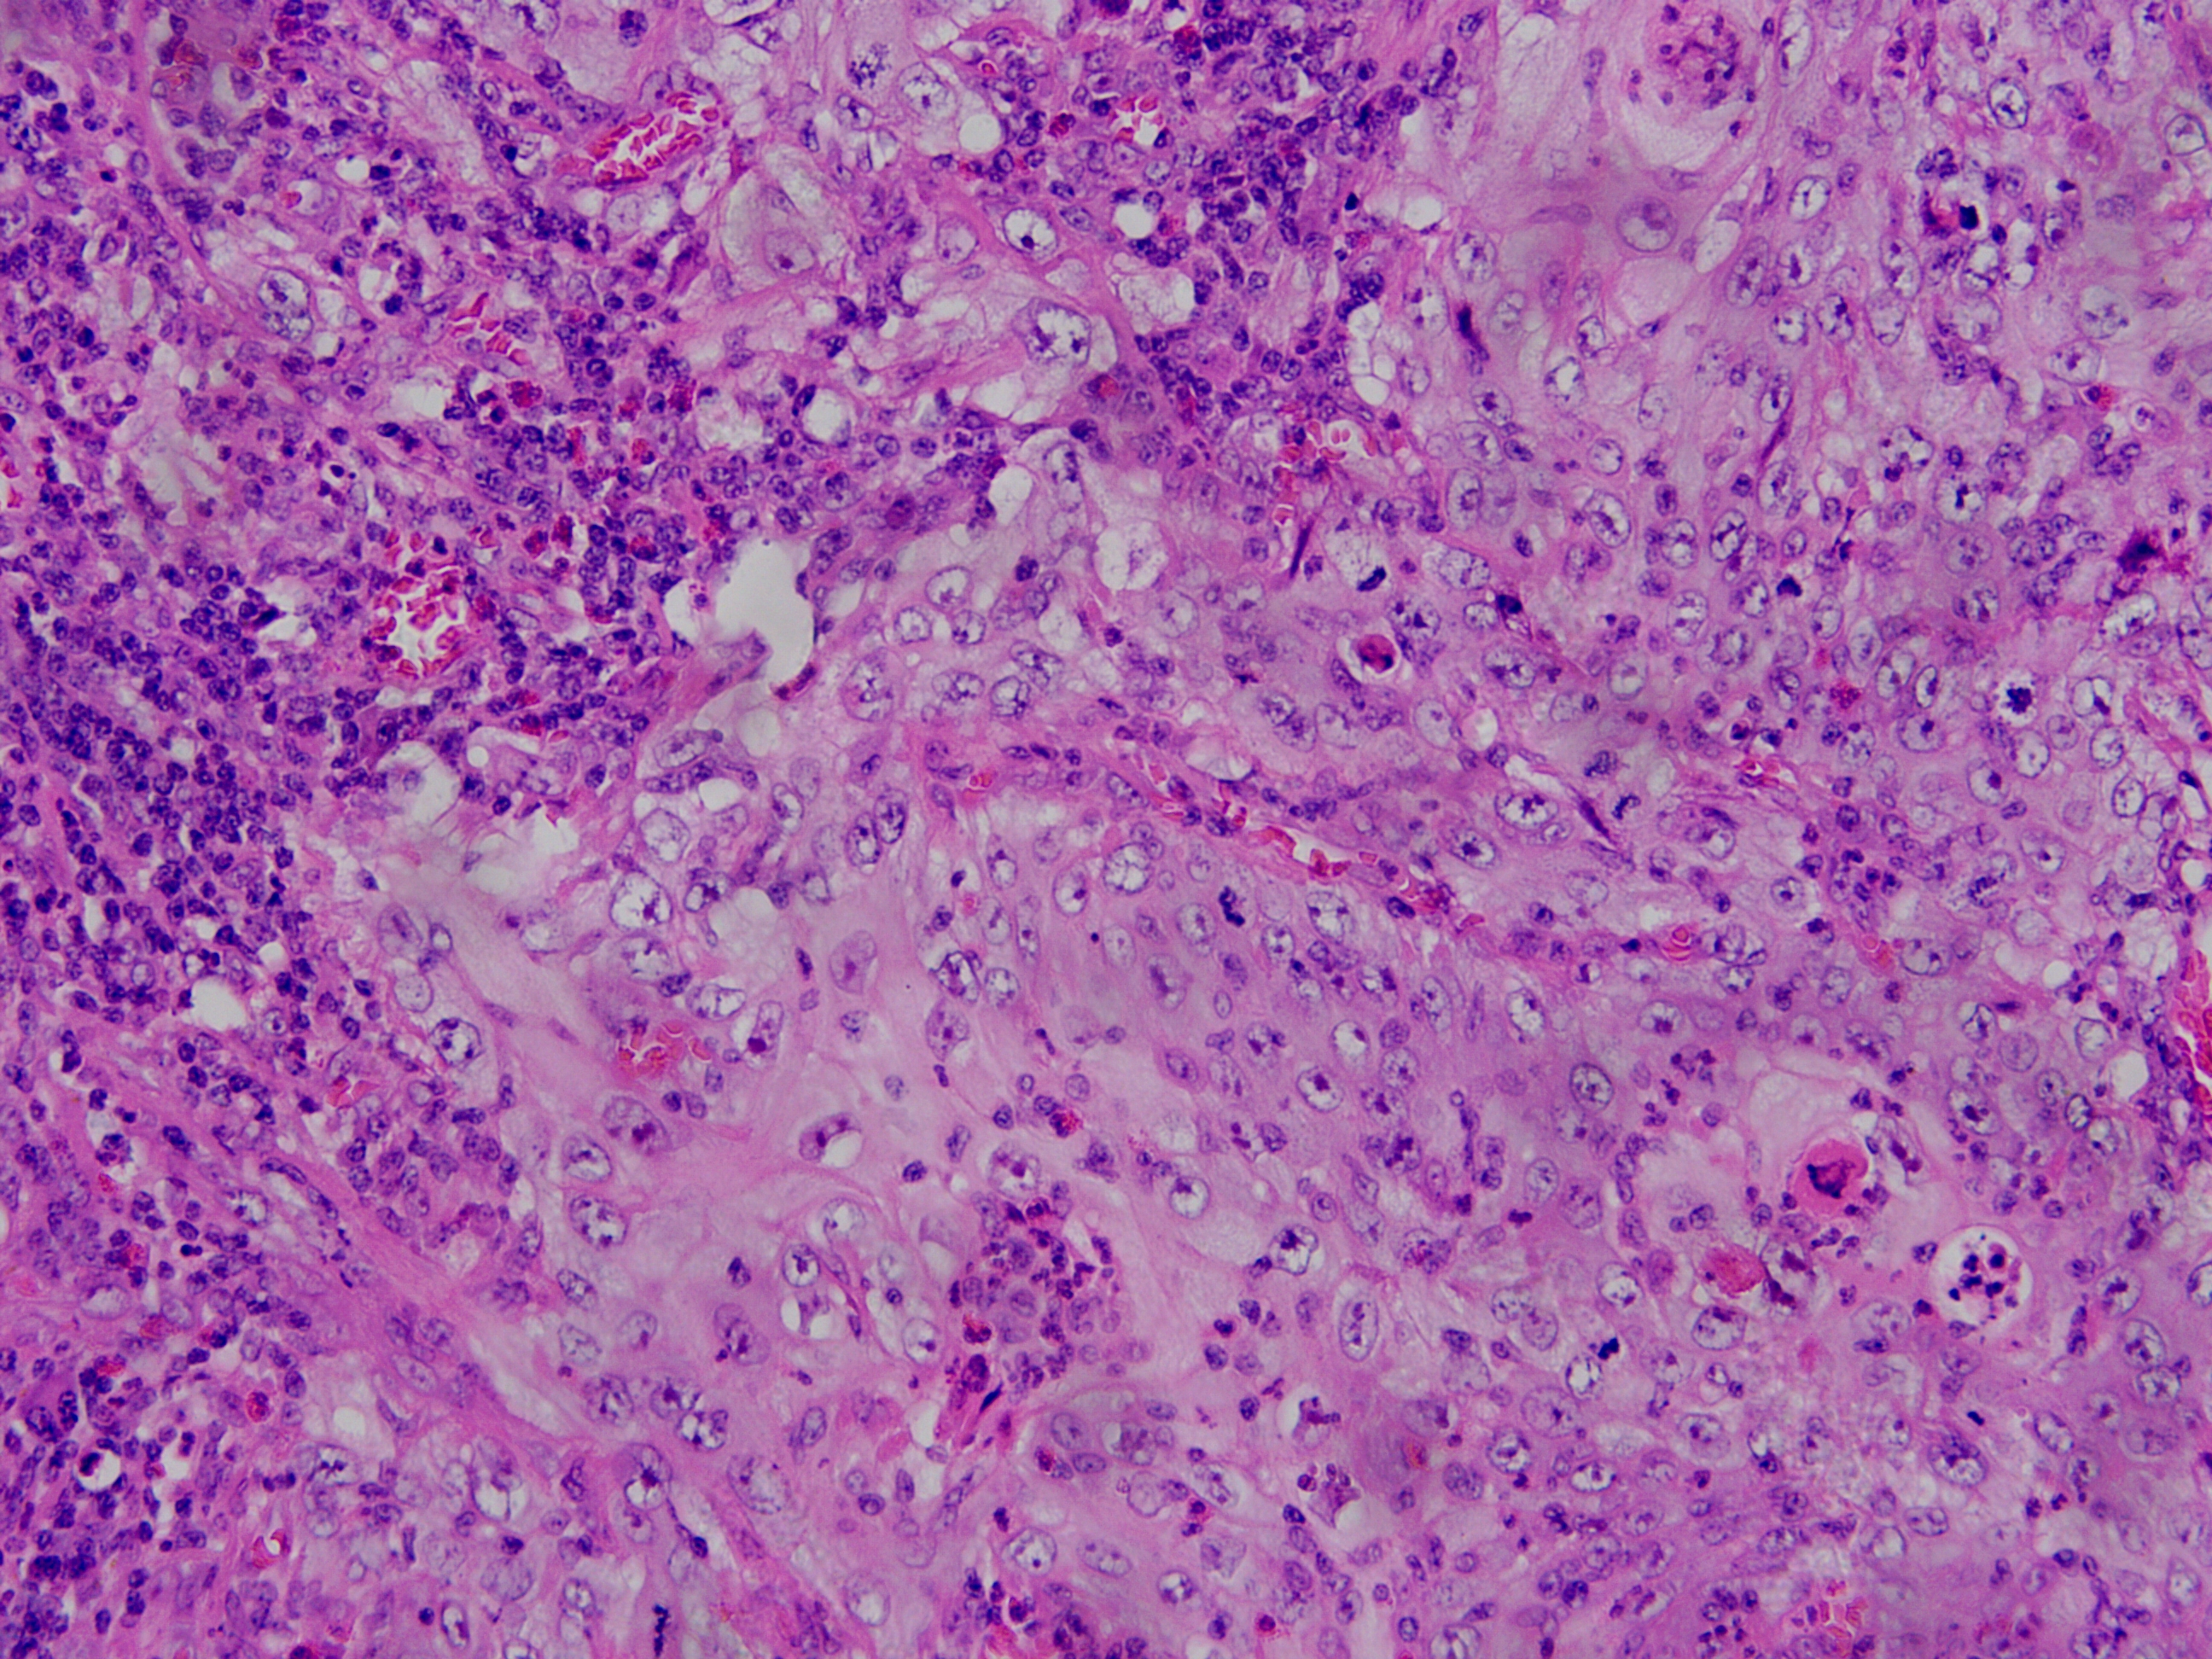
Image 1: H&E stain, 20x objective.
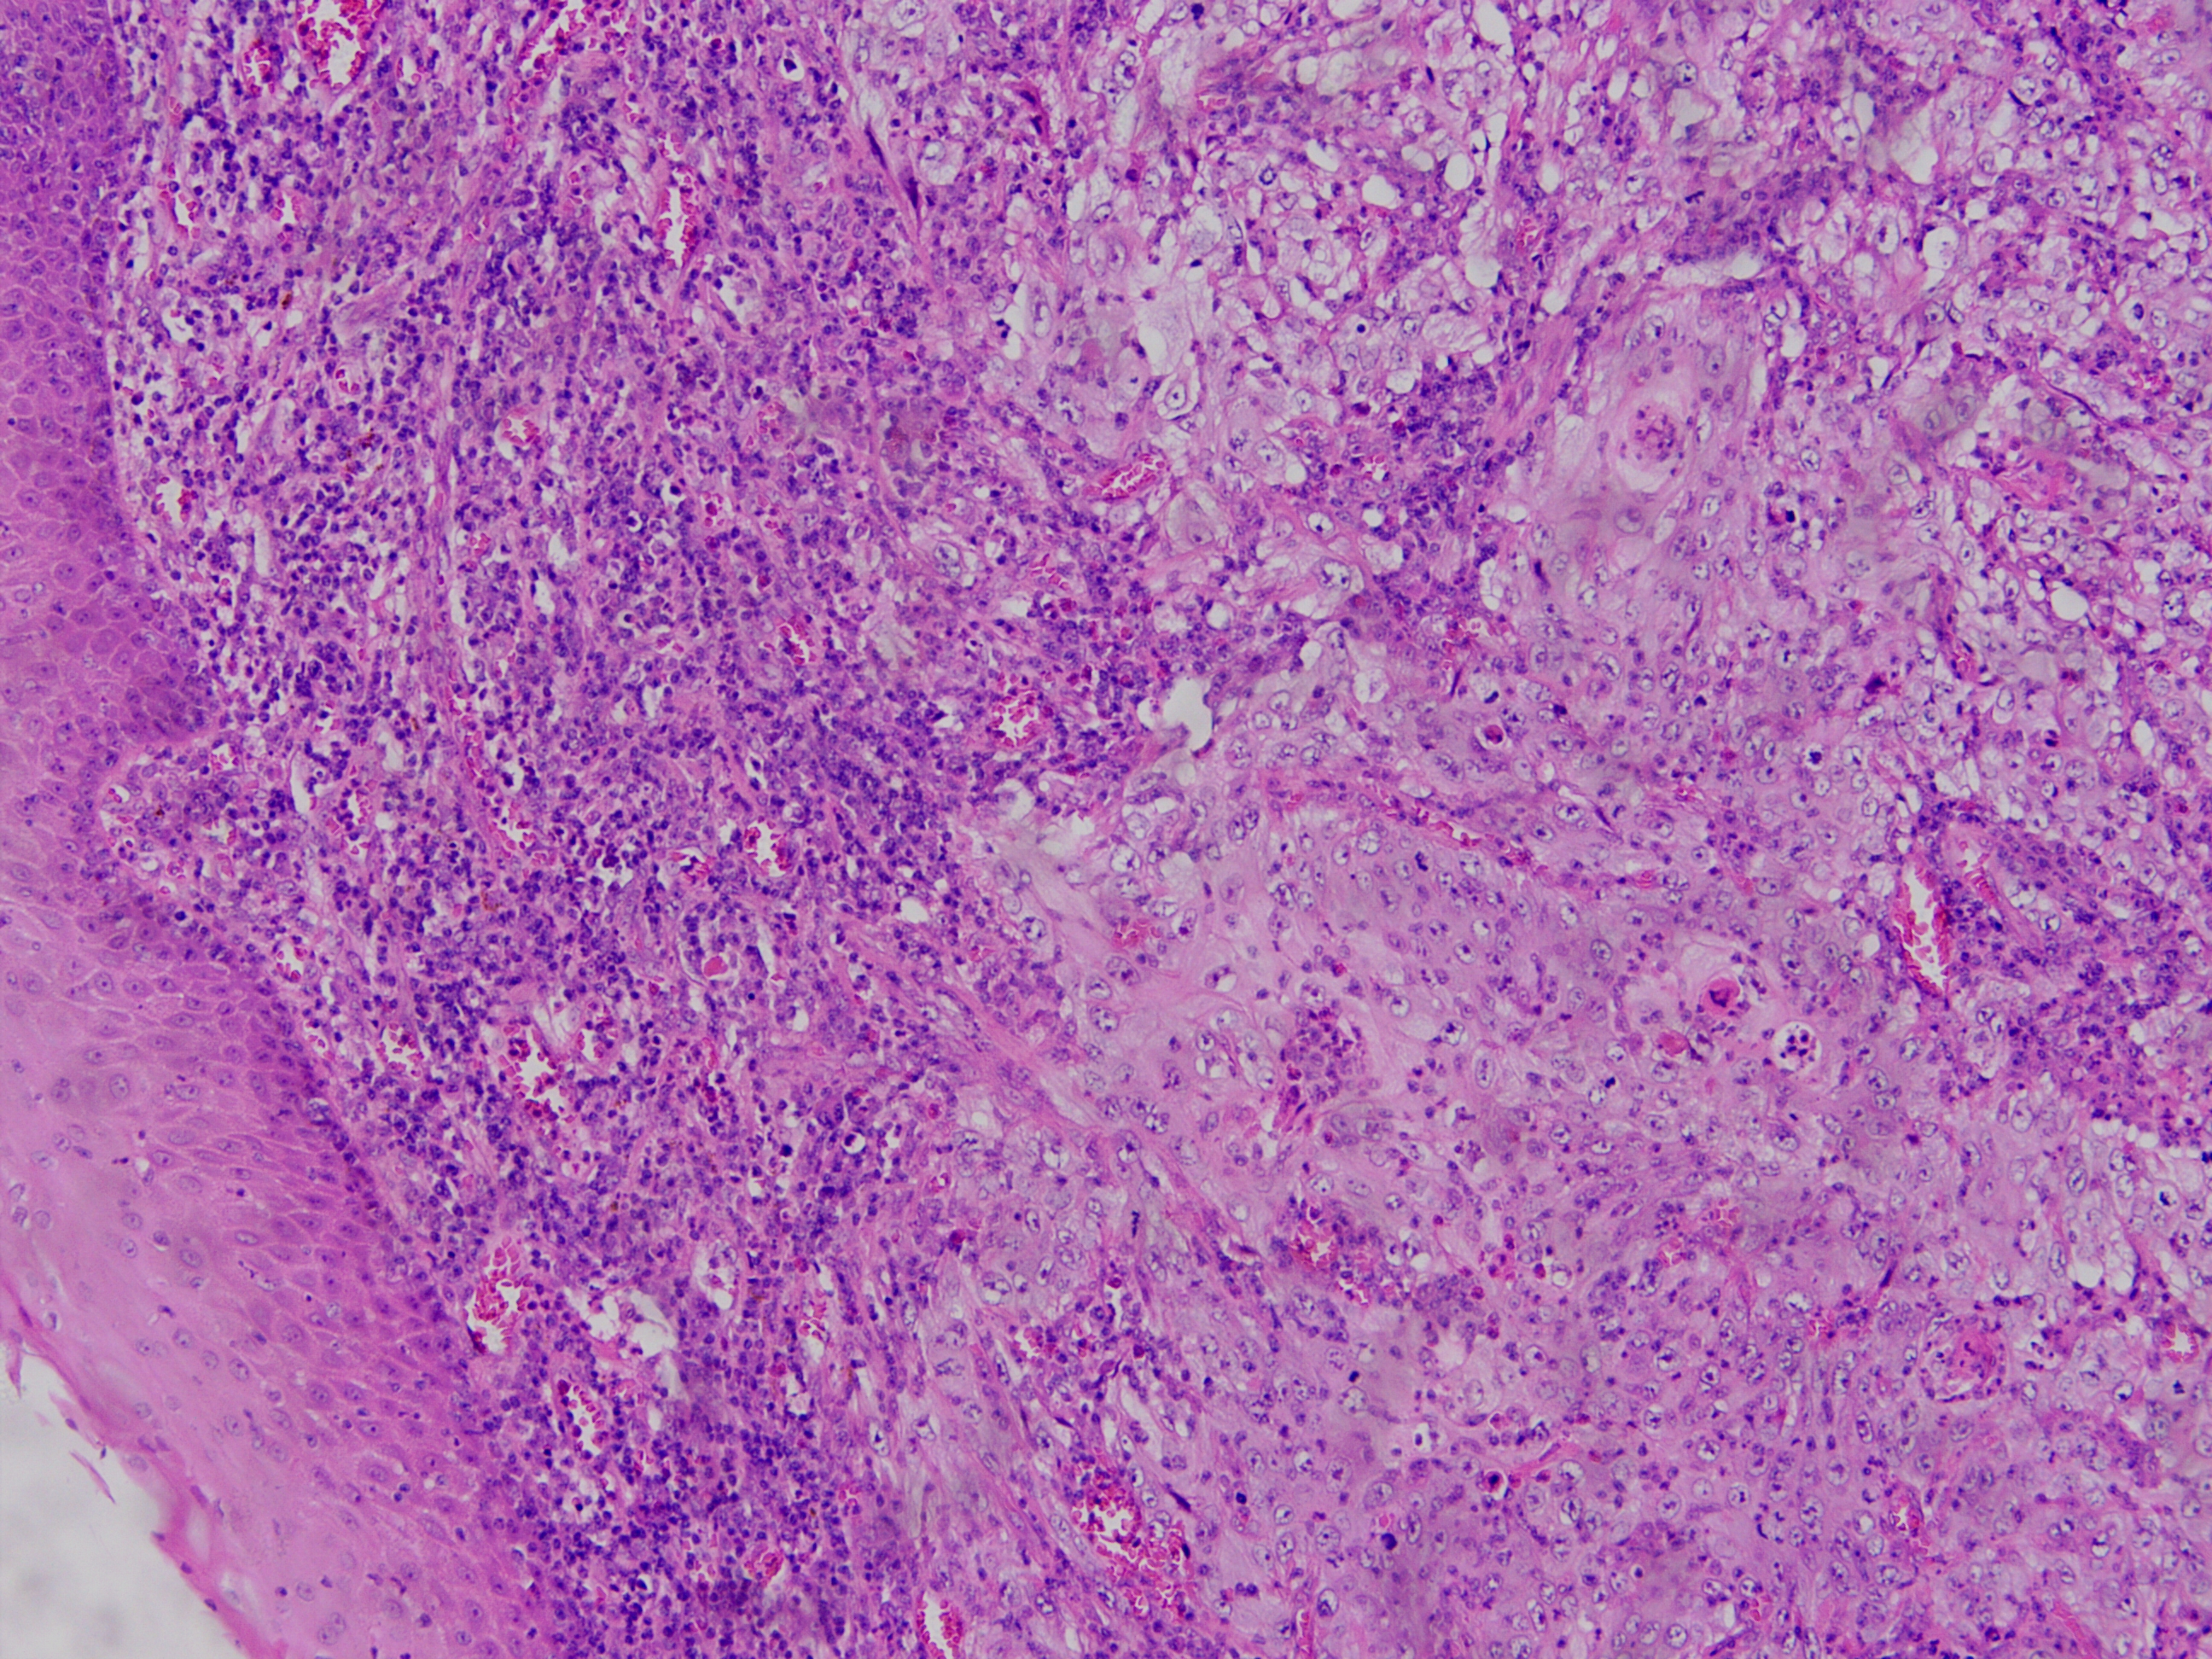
Image 2: H&E stain, 10x objective.
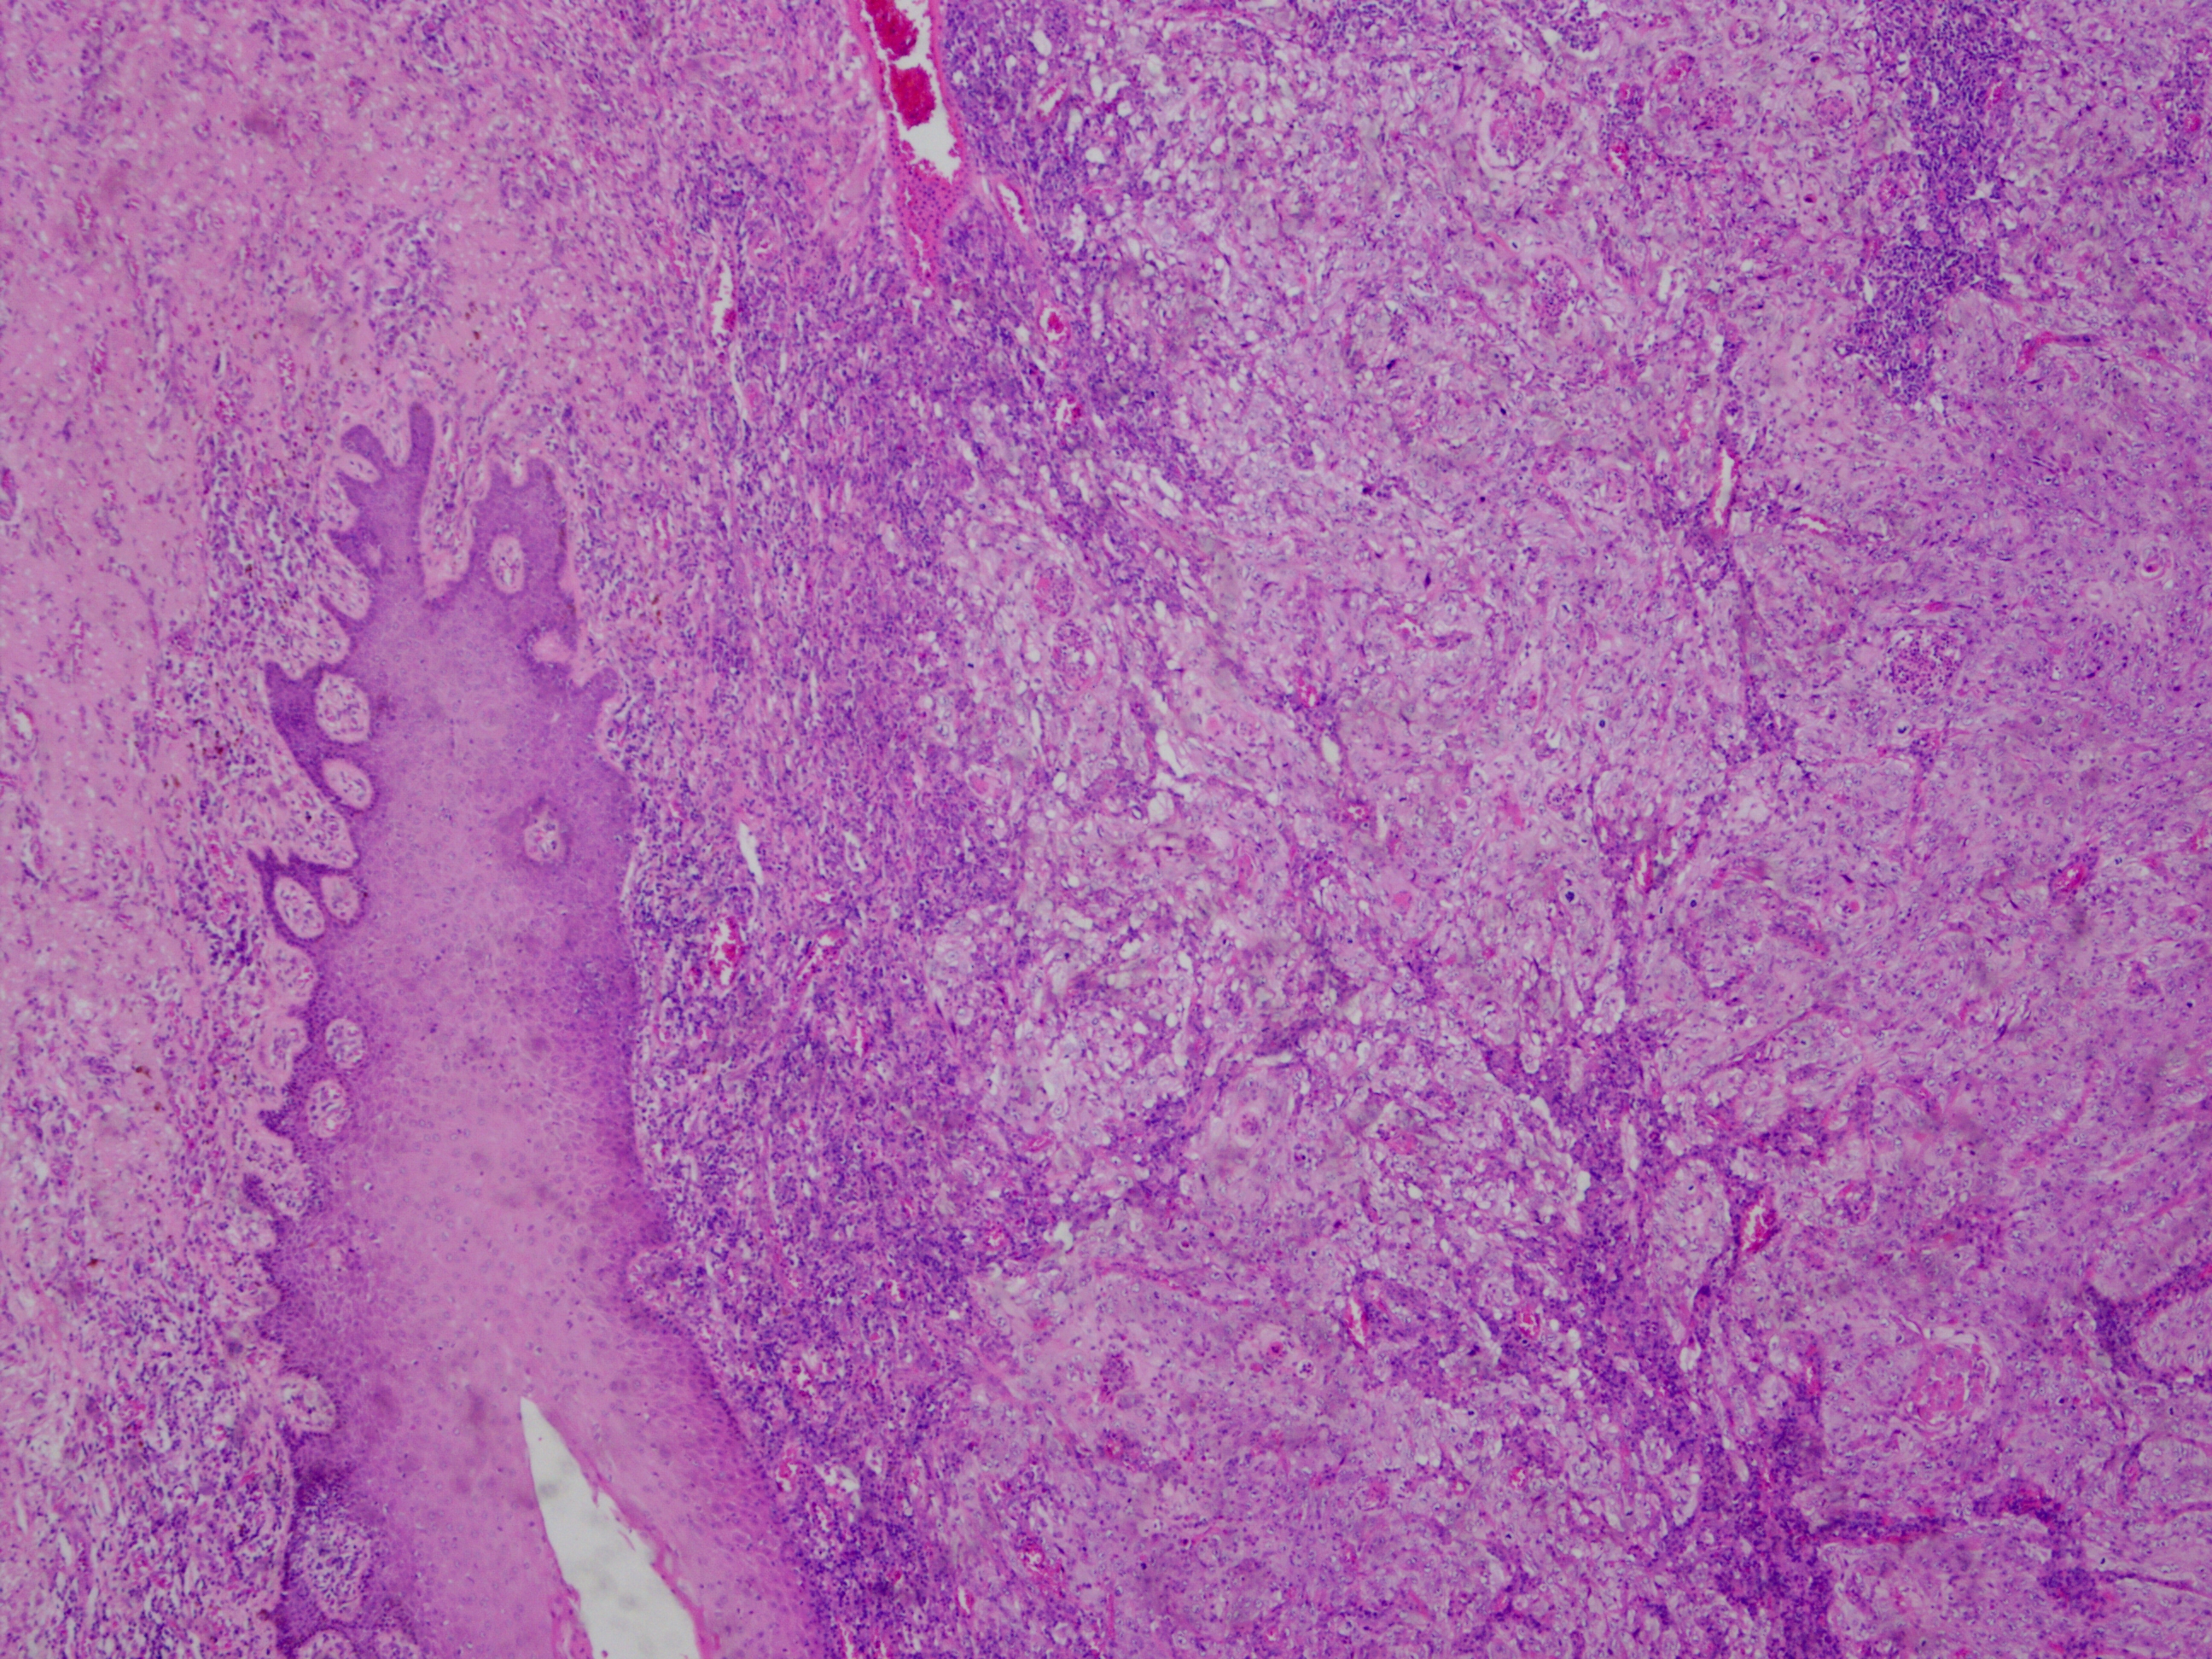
Image 3: H&E stain, 4x objective.
Formalin-fixed, paraffin-embedded tissue from the oral cavity or oropharynx, stained with H&E; three microscope photos from the tumor.
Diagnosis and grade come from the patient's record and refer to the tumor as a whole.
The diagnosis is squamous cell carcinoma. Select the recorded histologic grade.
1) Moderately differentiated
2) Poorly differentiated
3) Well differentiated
Moderately differentiated (option 1).